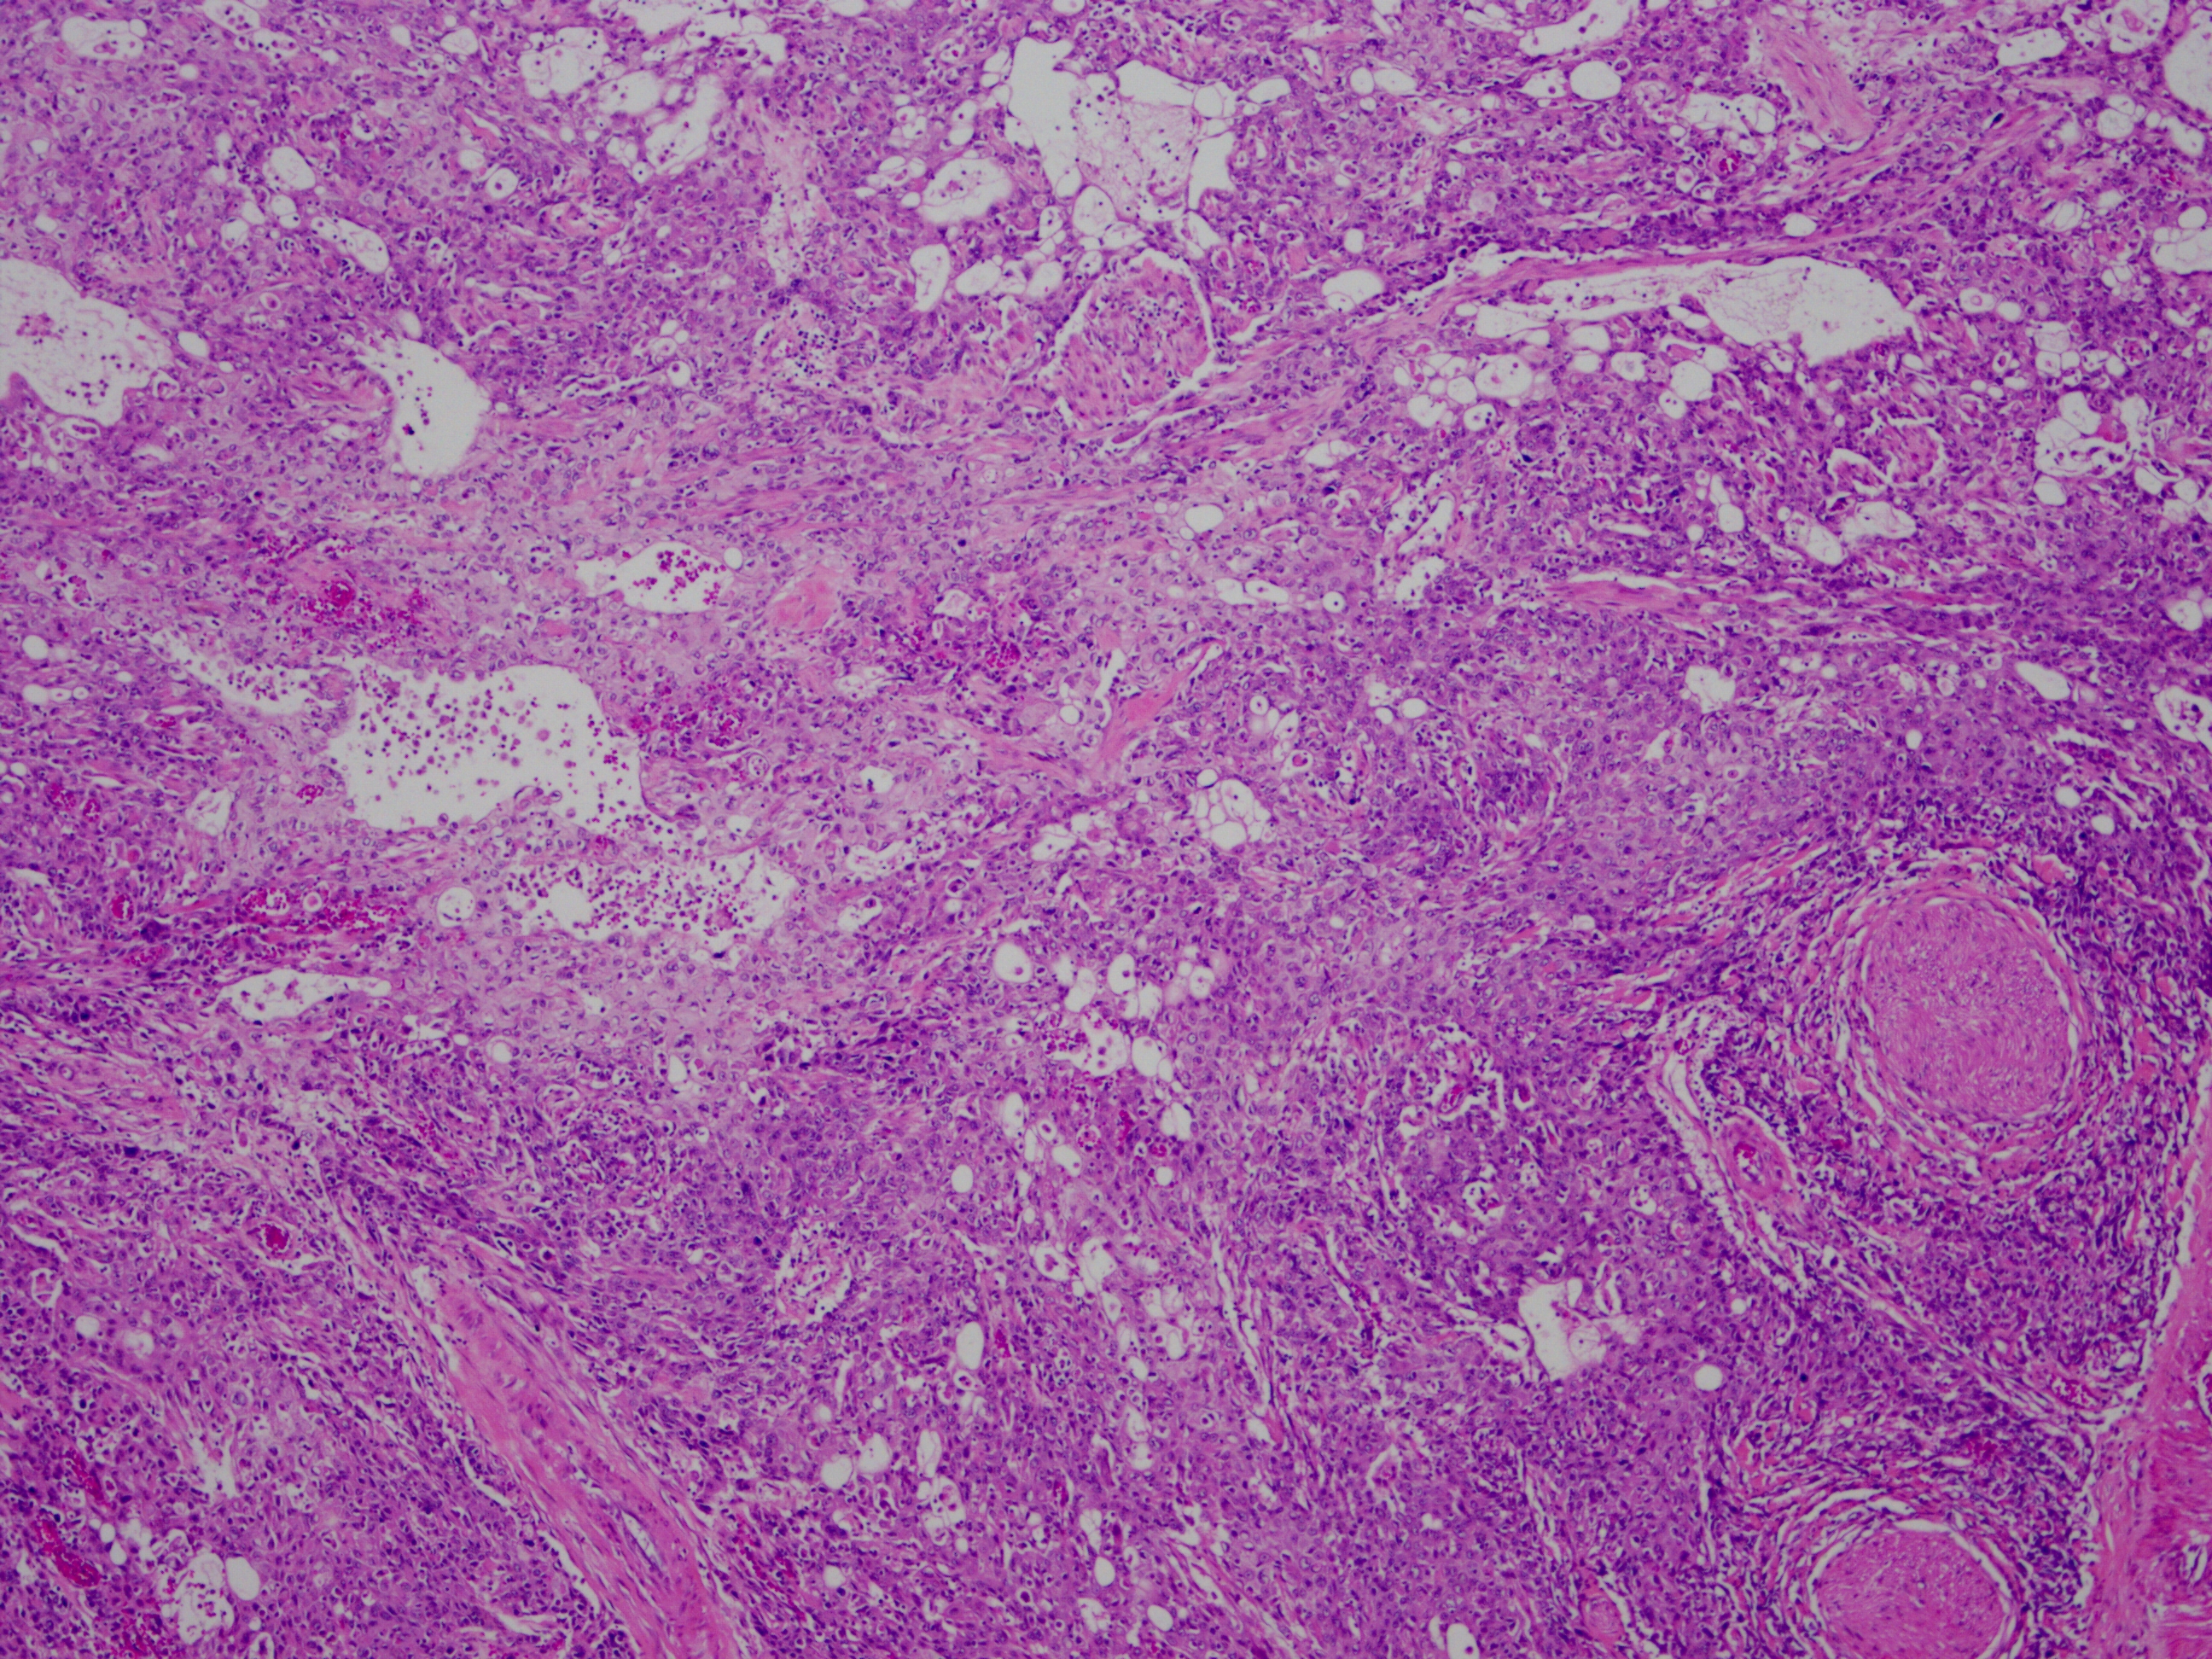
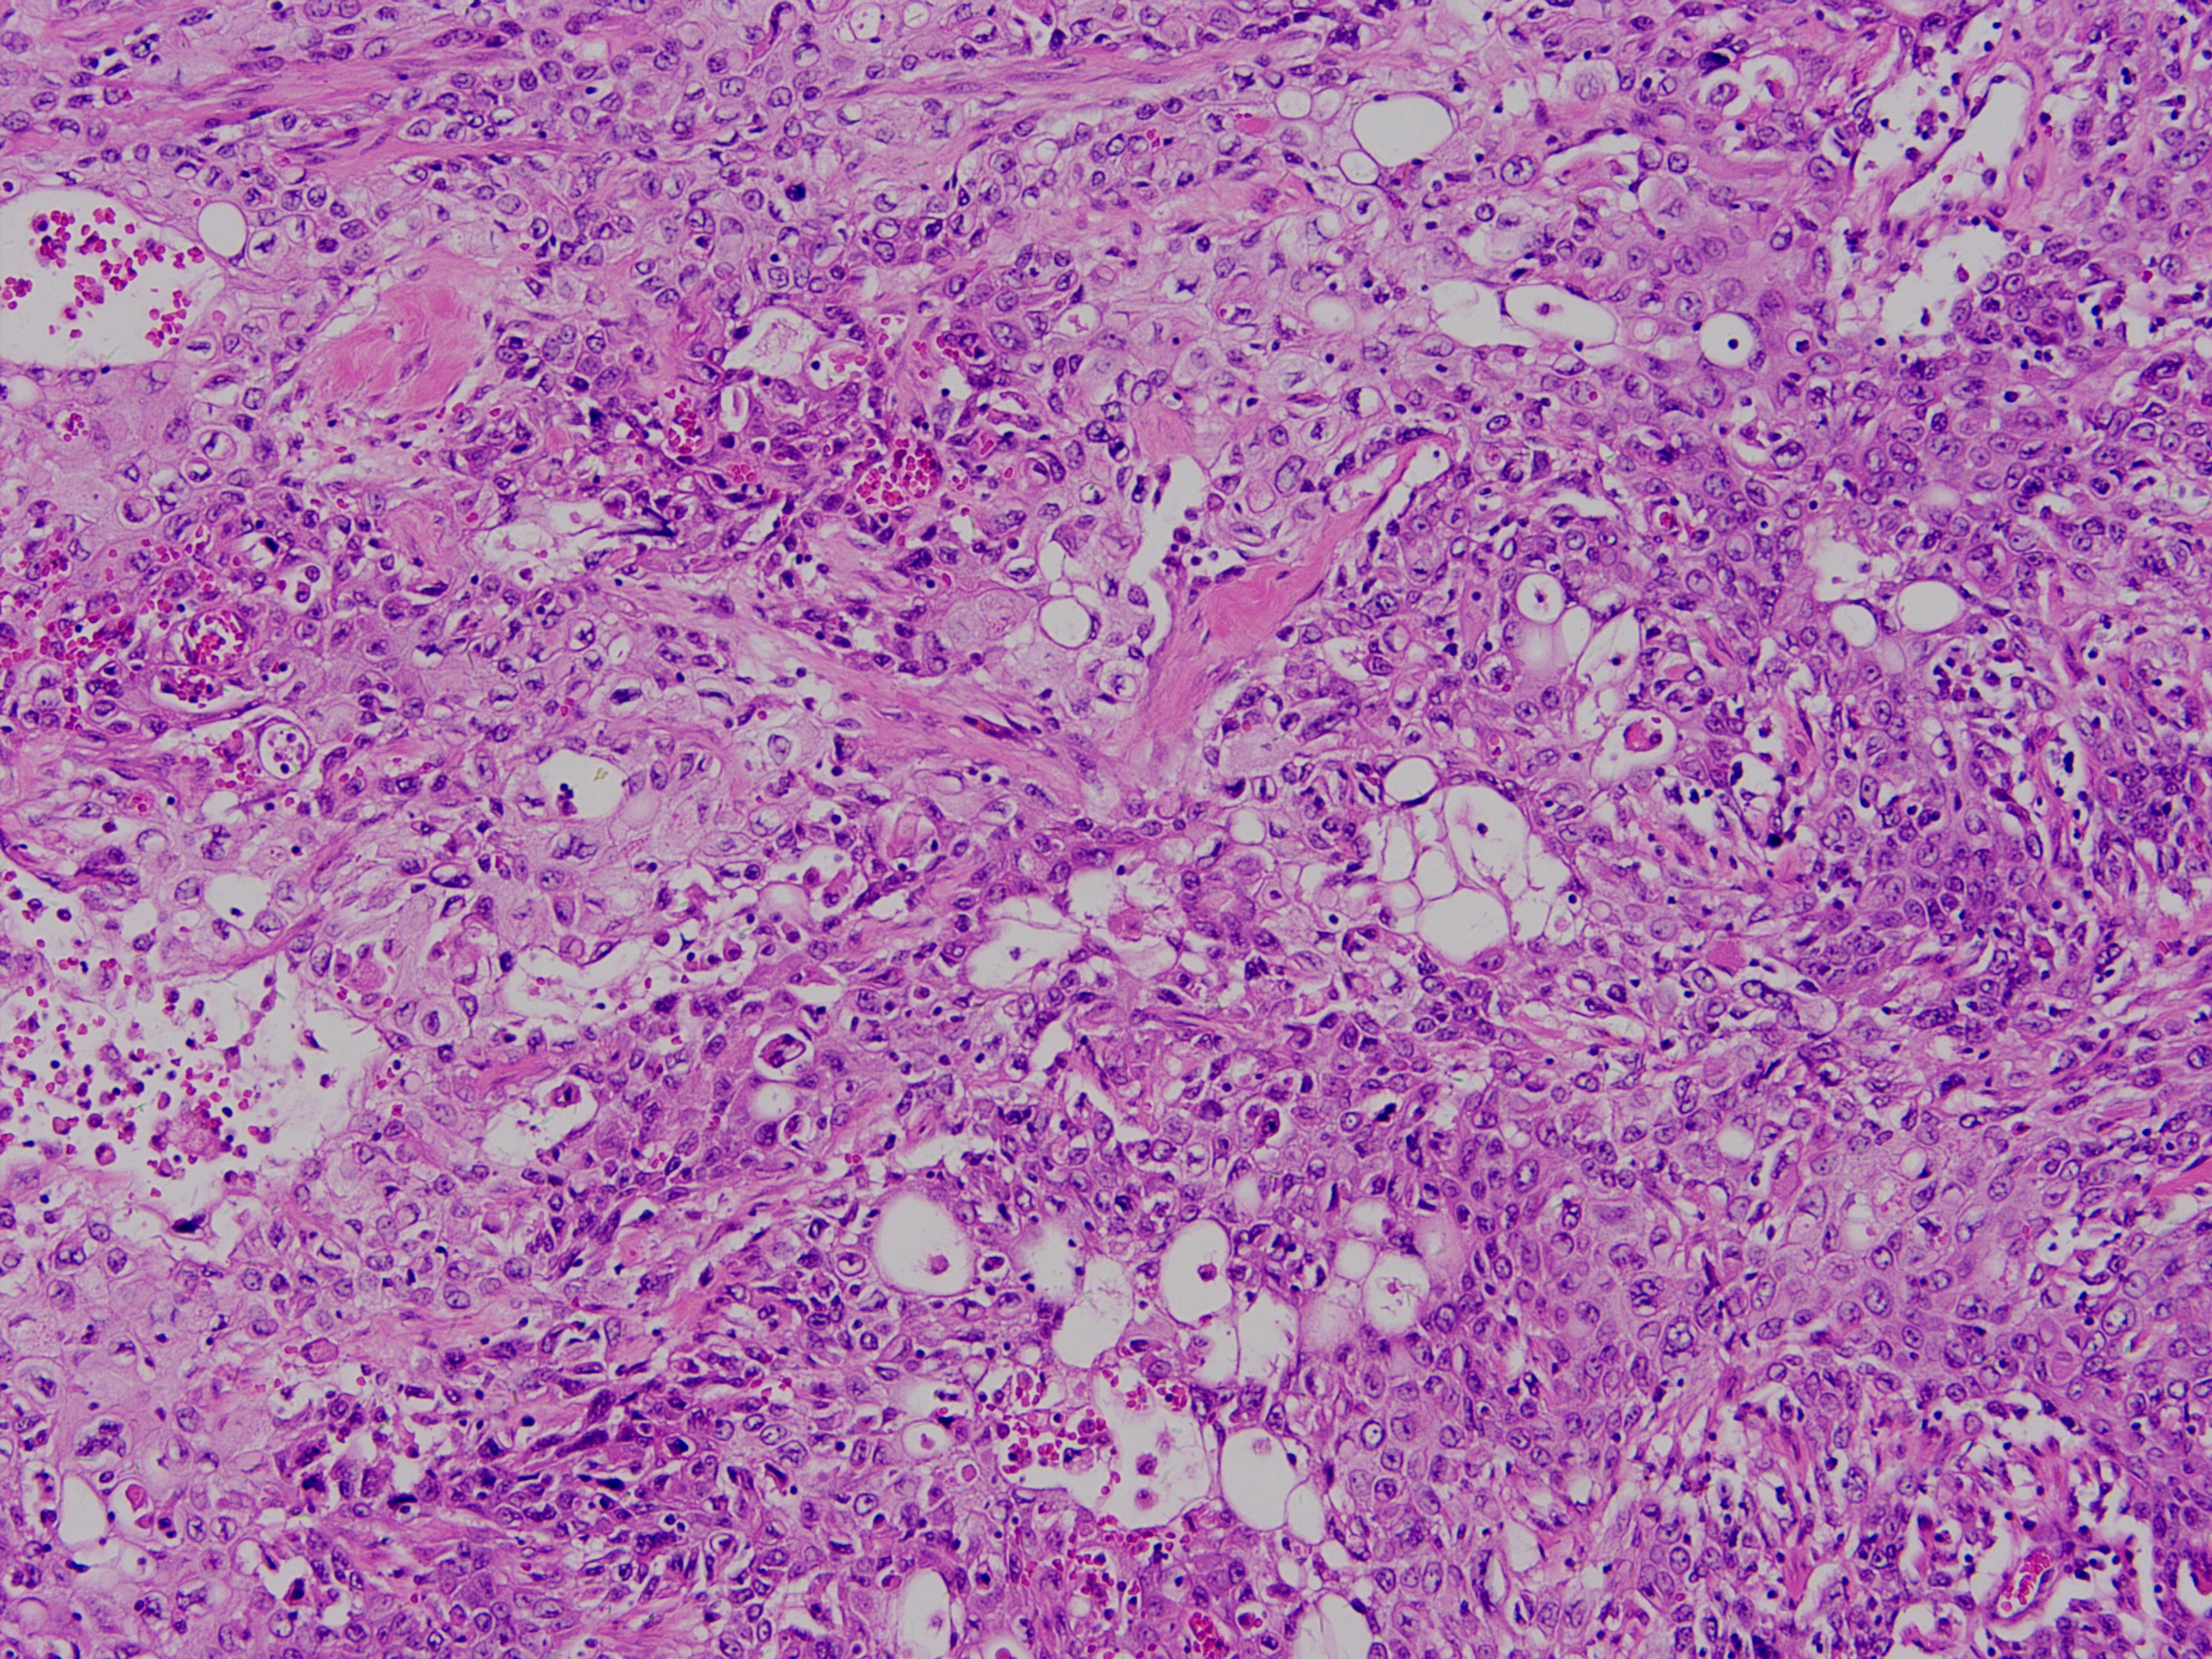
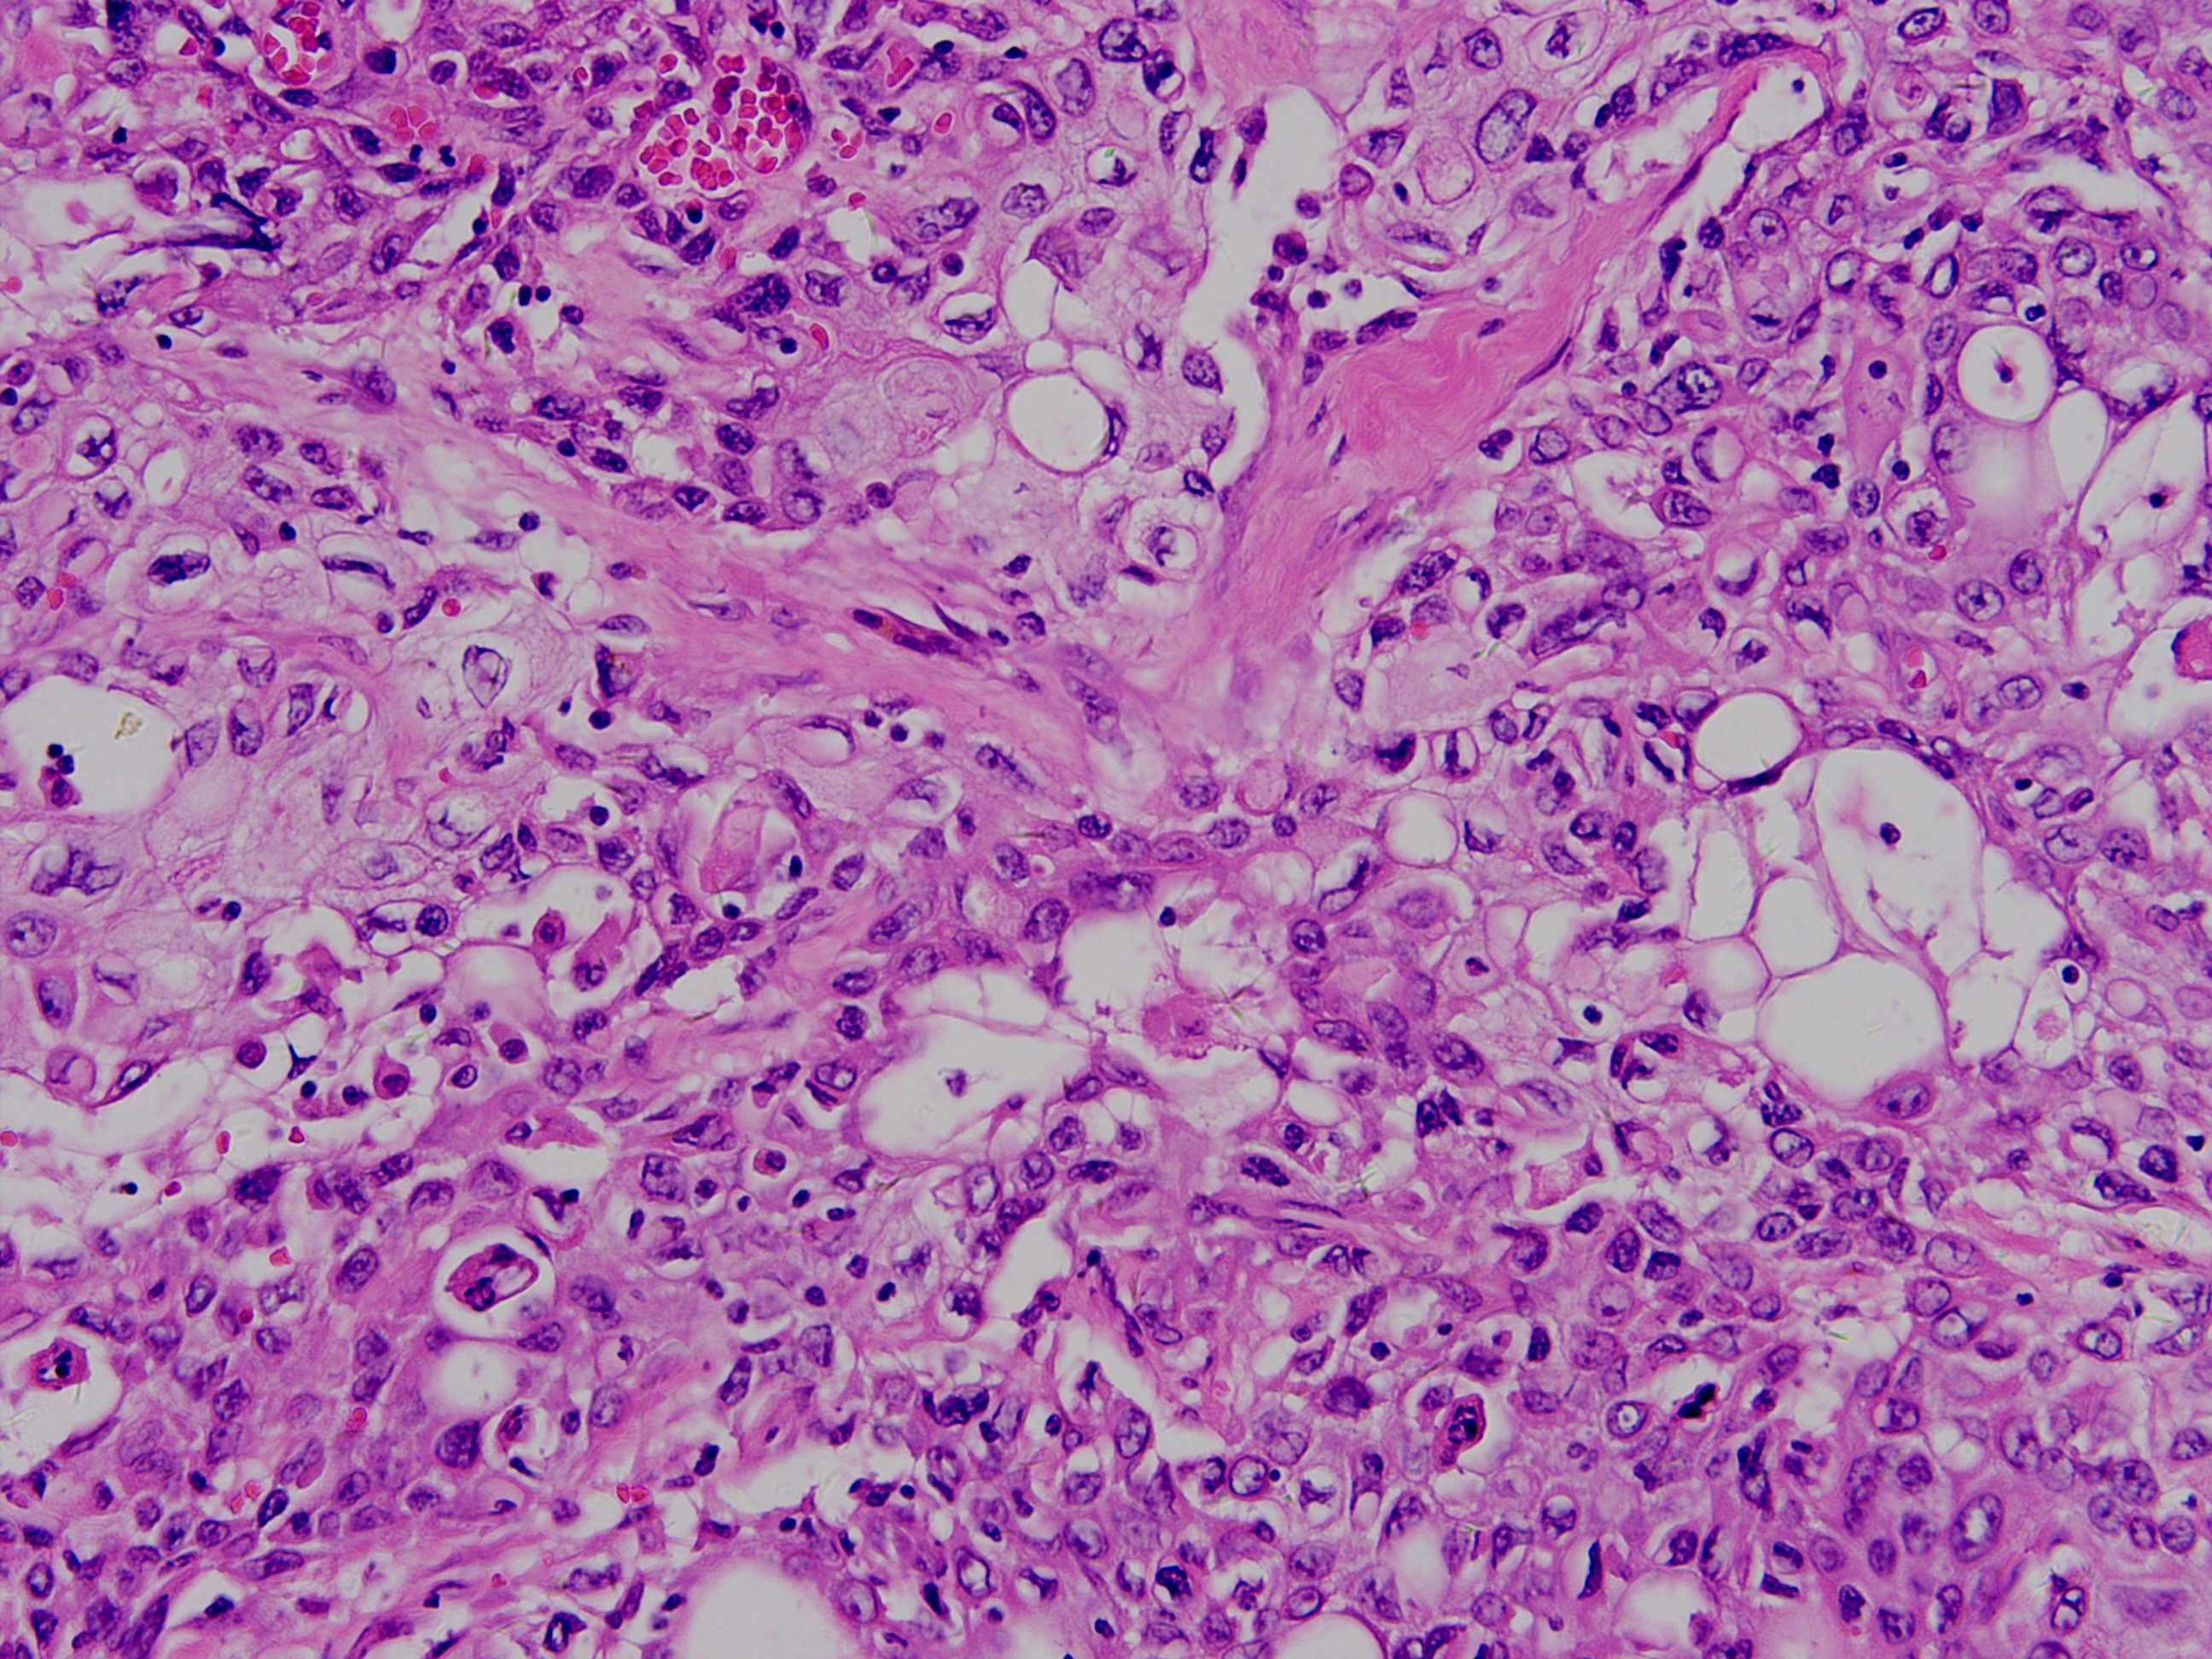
Three microscope photos with objectives of 4×, 10× and 20×, in that order: a lesion removed from the tongue, stained with H&E, showing the core of the tumor.
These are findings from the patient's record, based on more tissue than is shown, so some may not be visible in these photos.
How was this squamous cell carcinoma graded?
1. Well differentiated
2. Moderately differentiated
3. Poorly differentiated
Poorly differentiated (option 3).
Recorded findings include perineural invasion and lymph node metastasis. There is no record of vascular invasion. The record gives the surgical margin as negative.